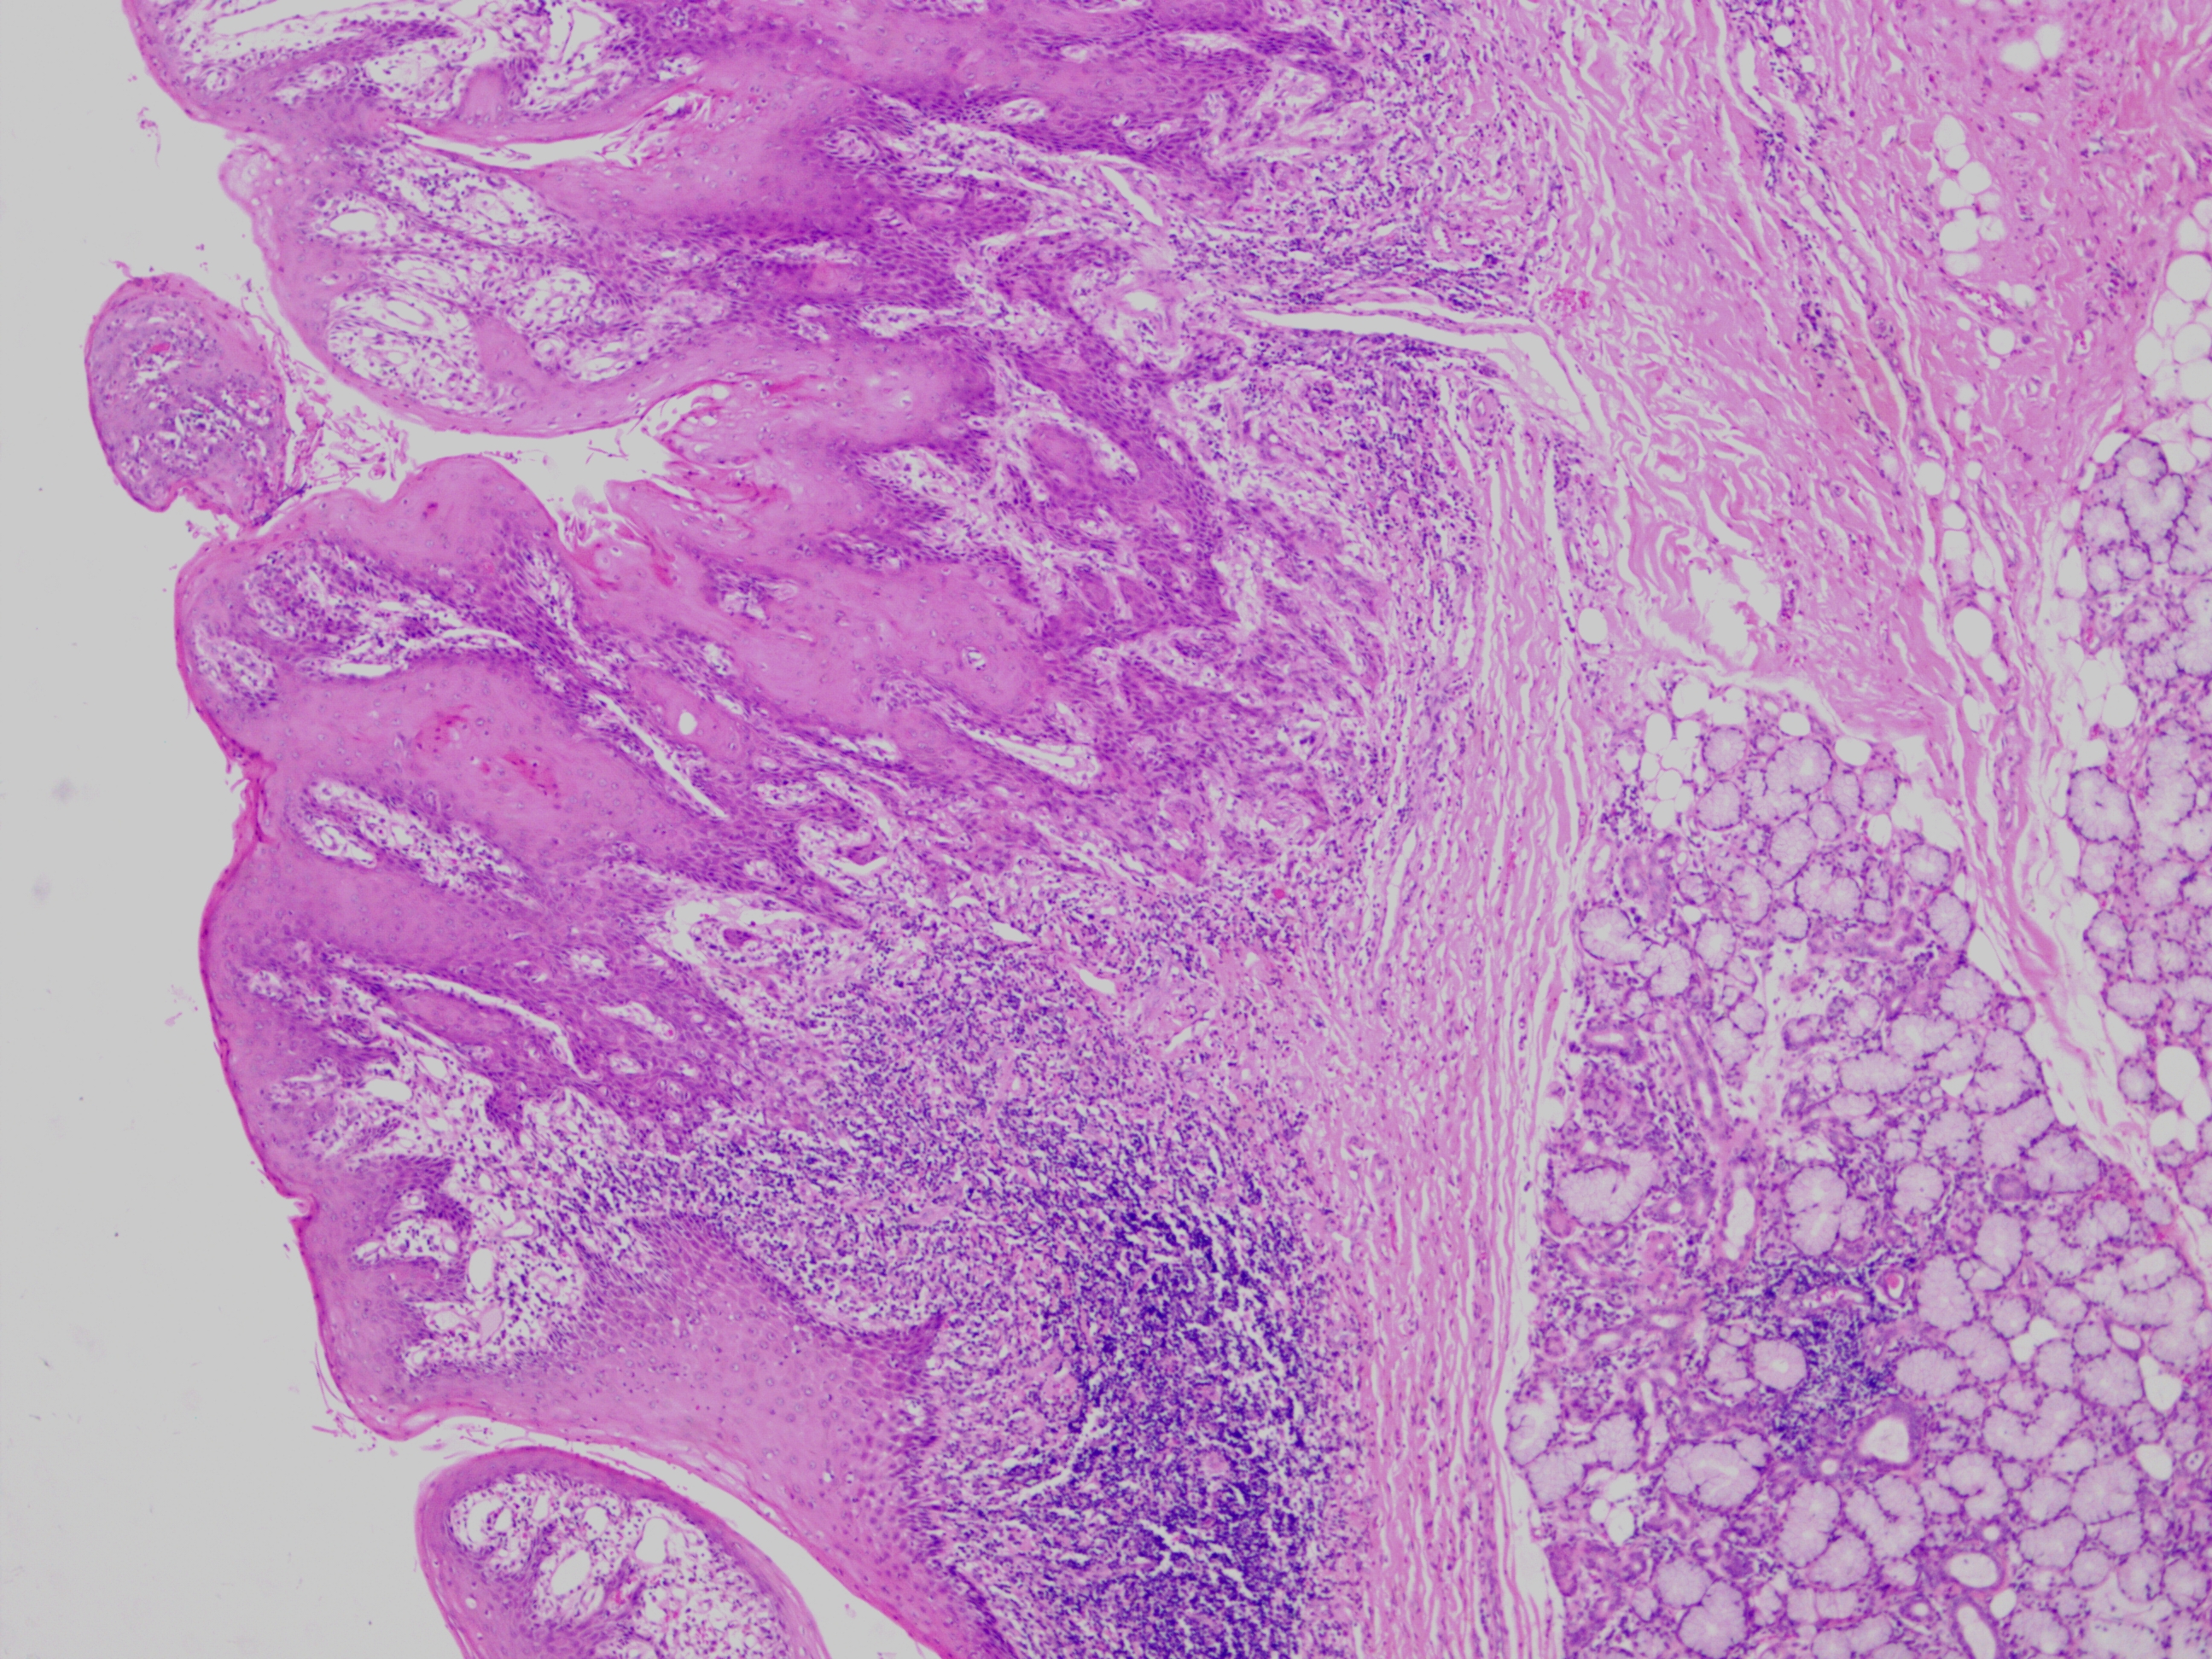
Above: 4x objective.
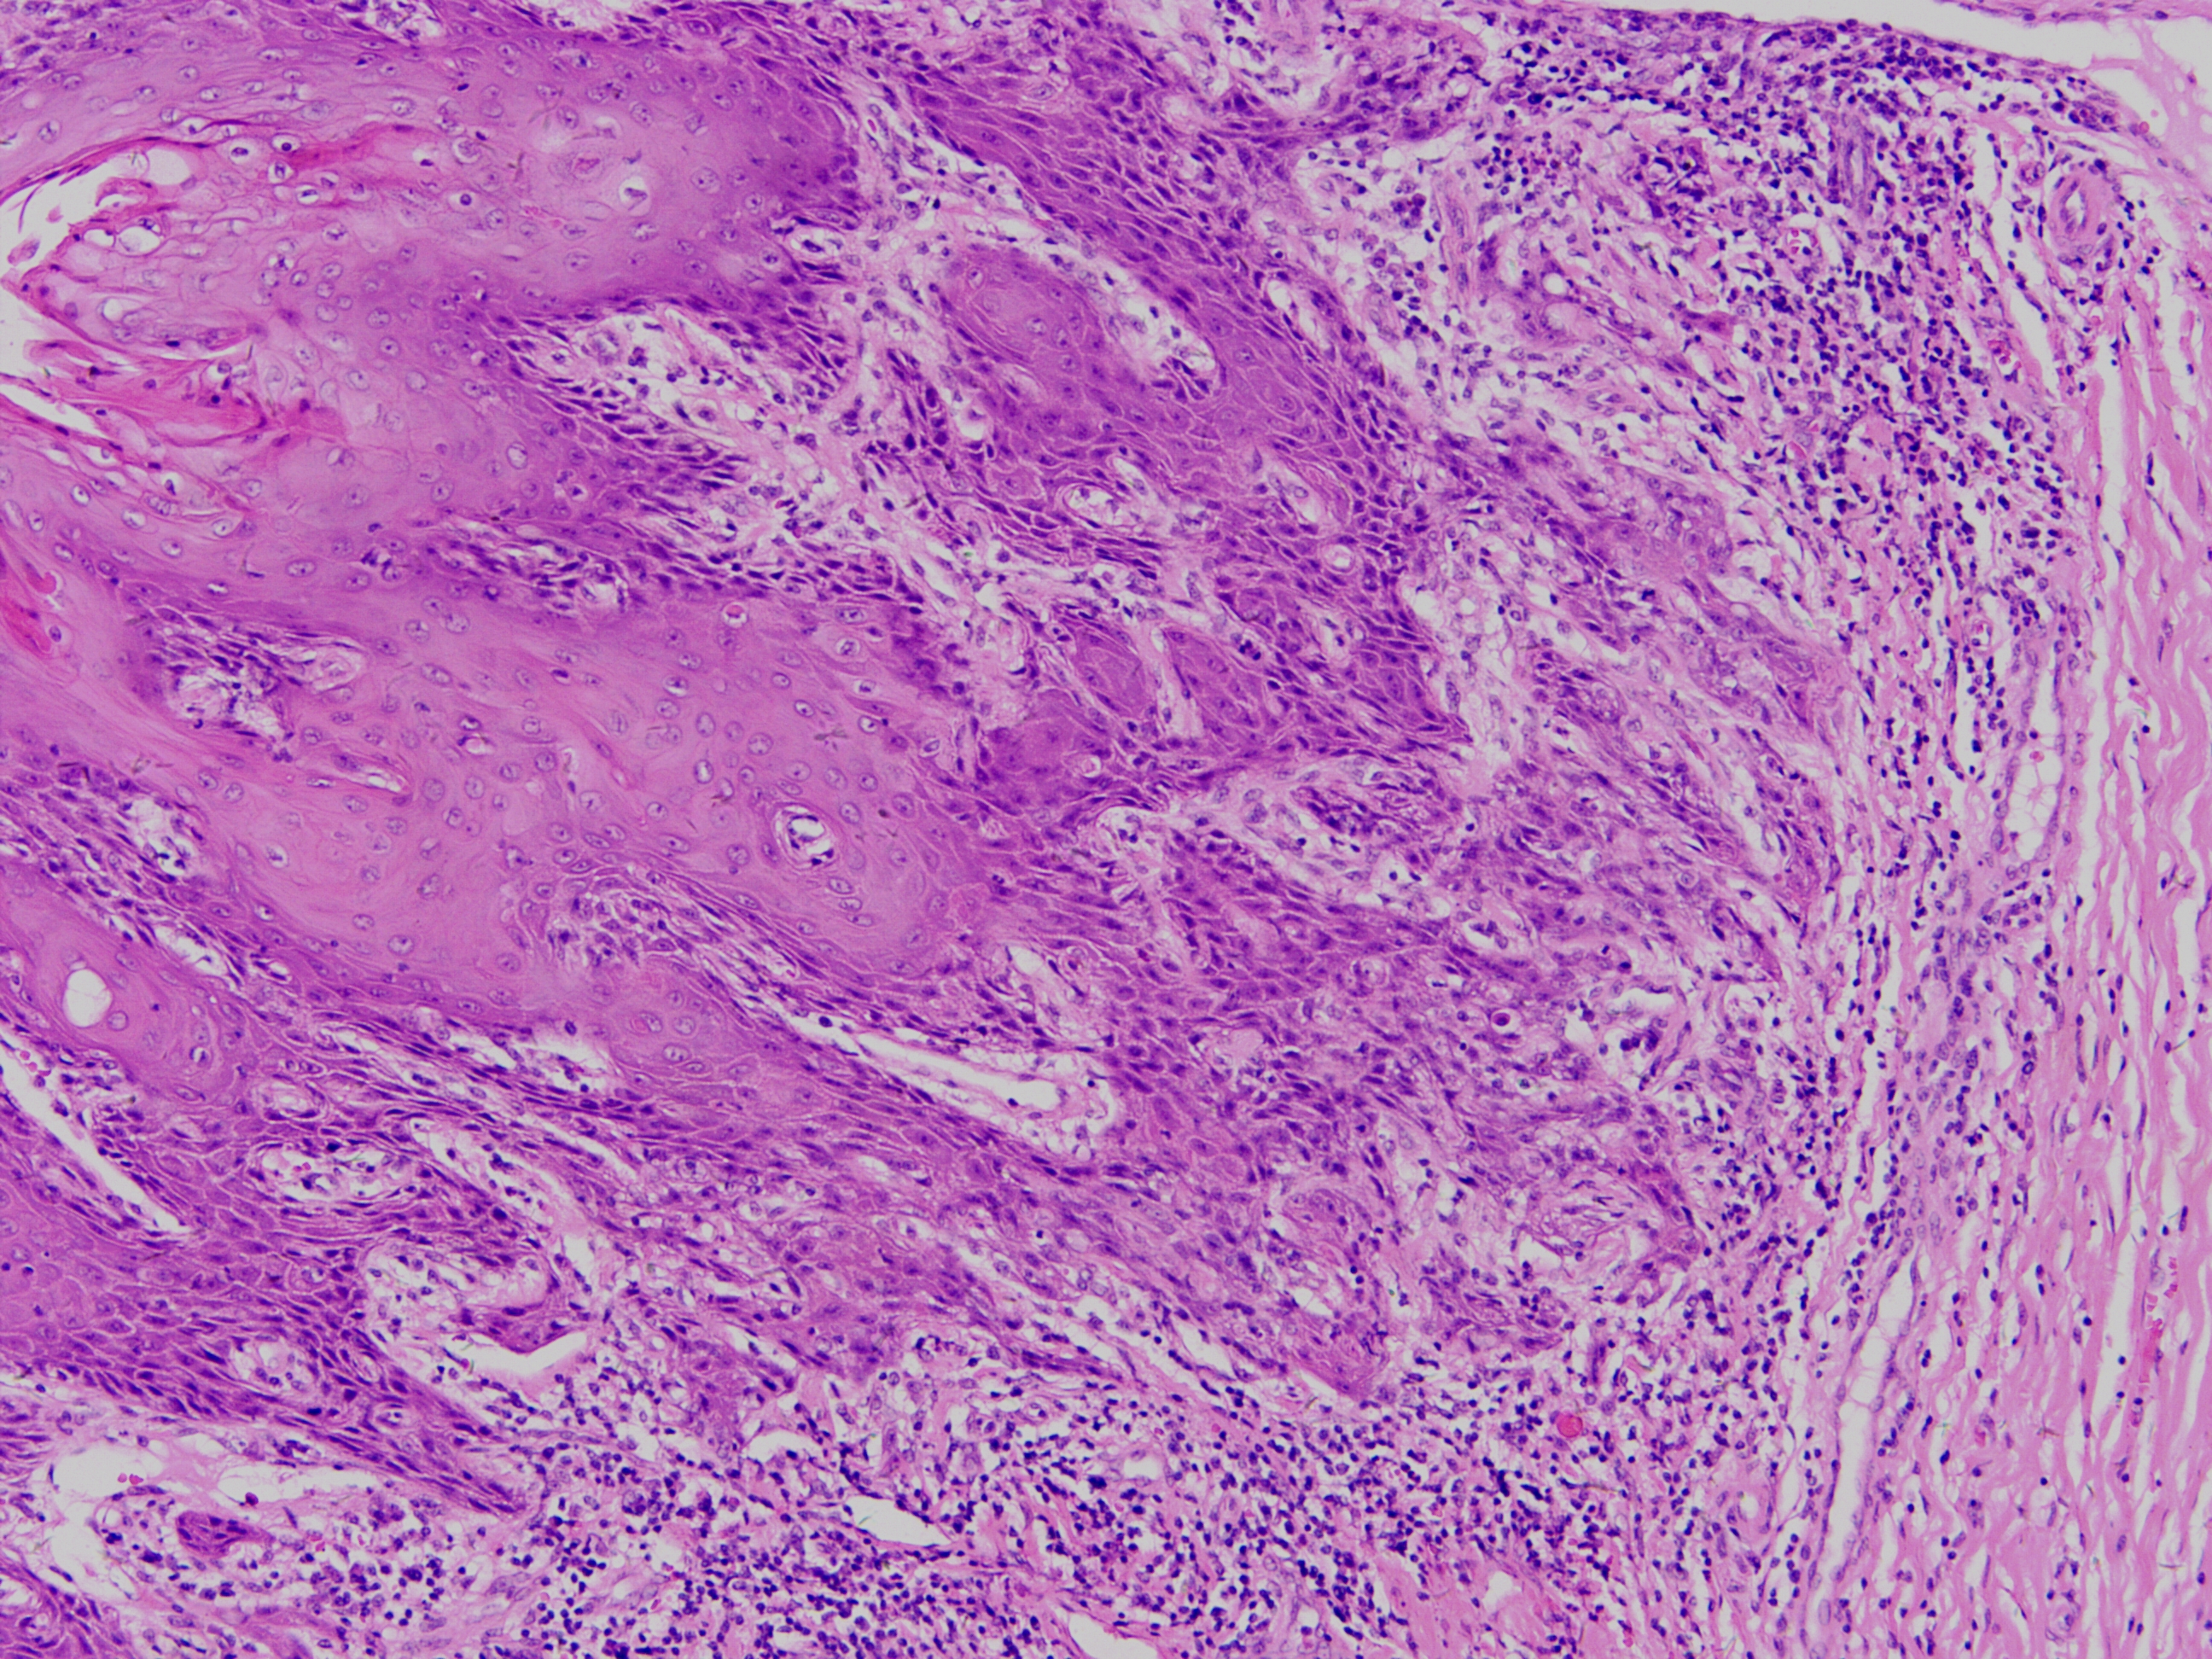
Above: 10x objective.
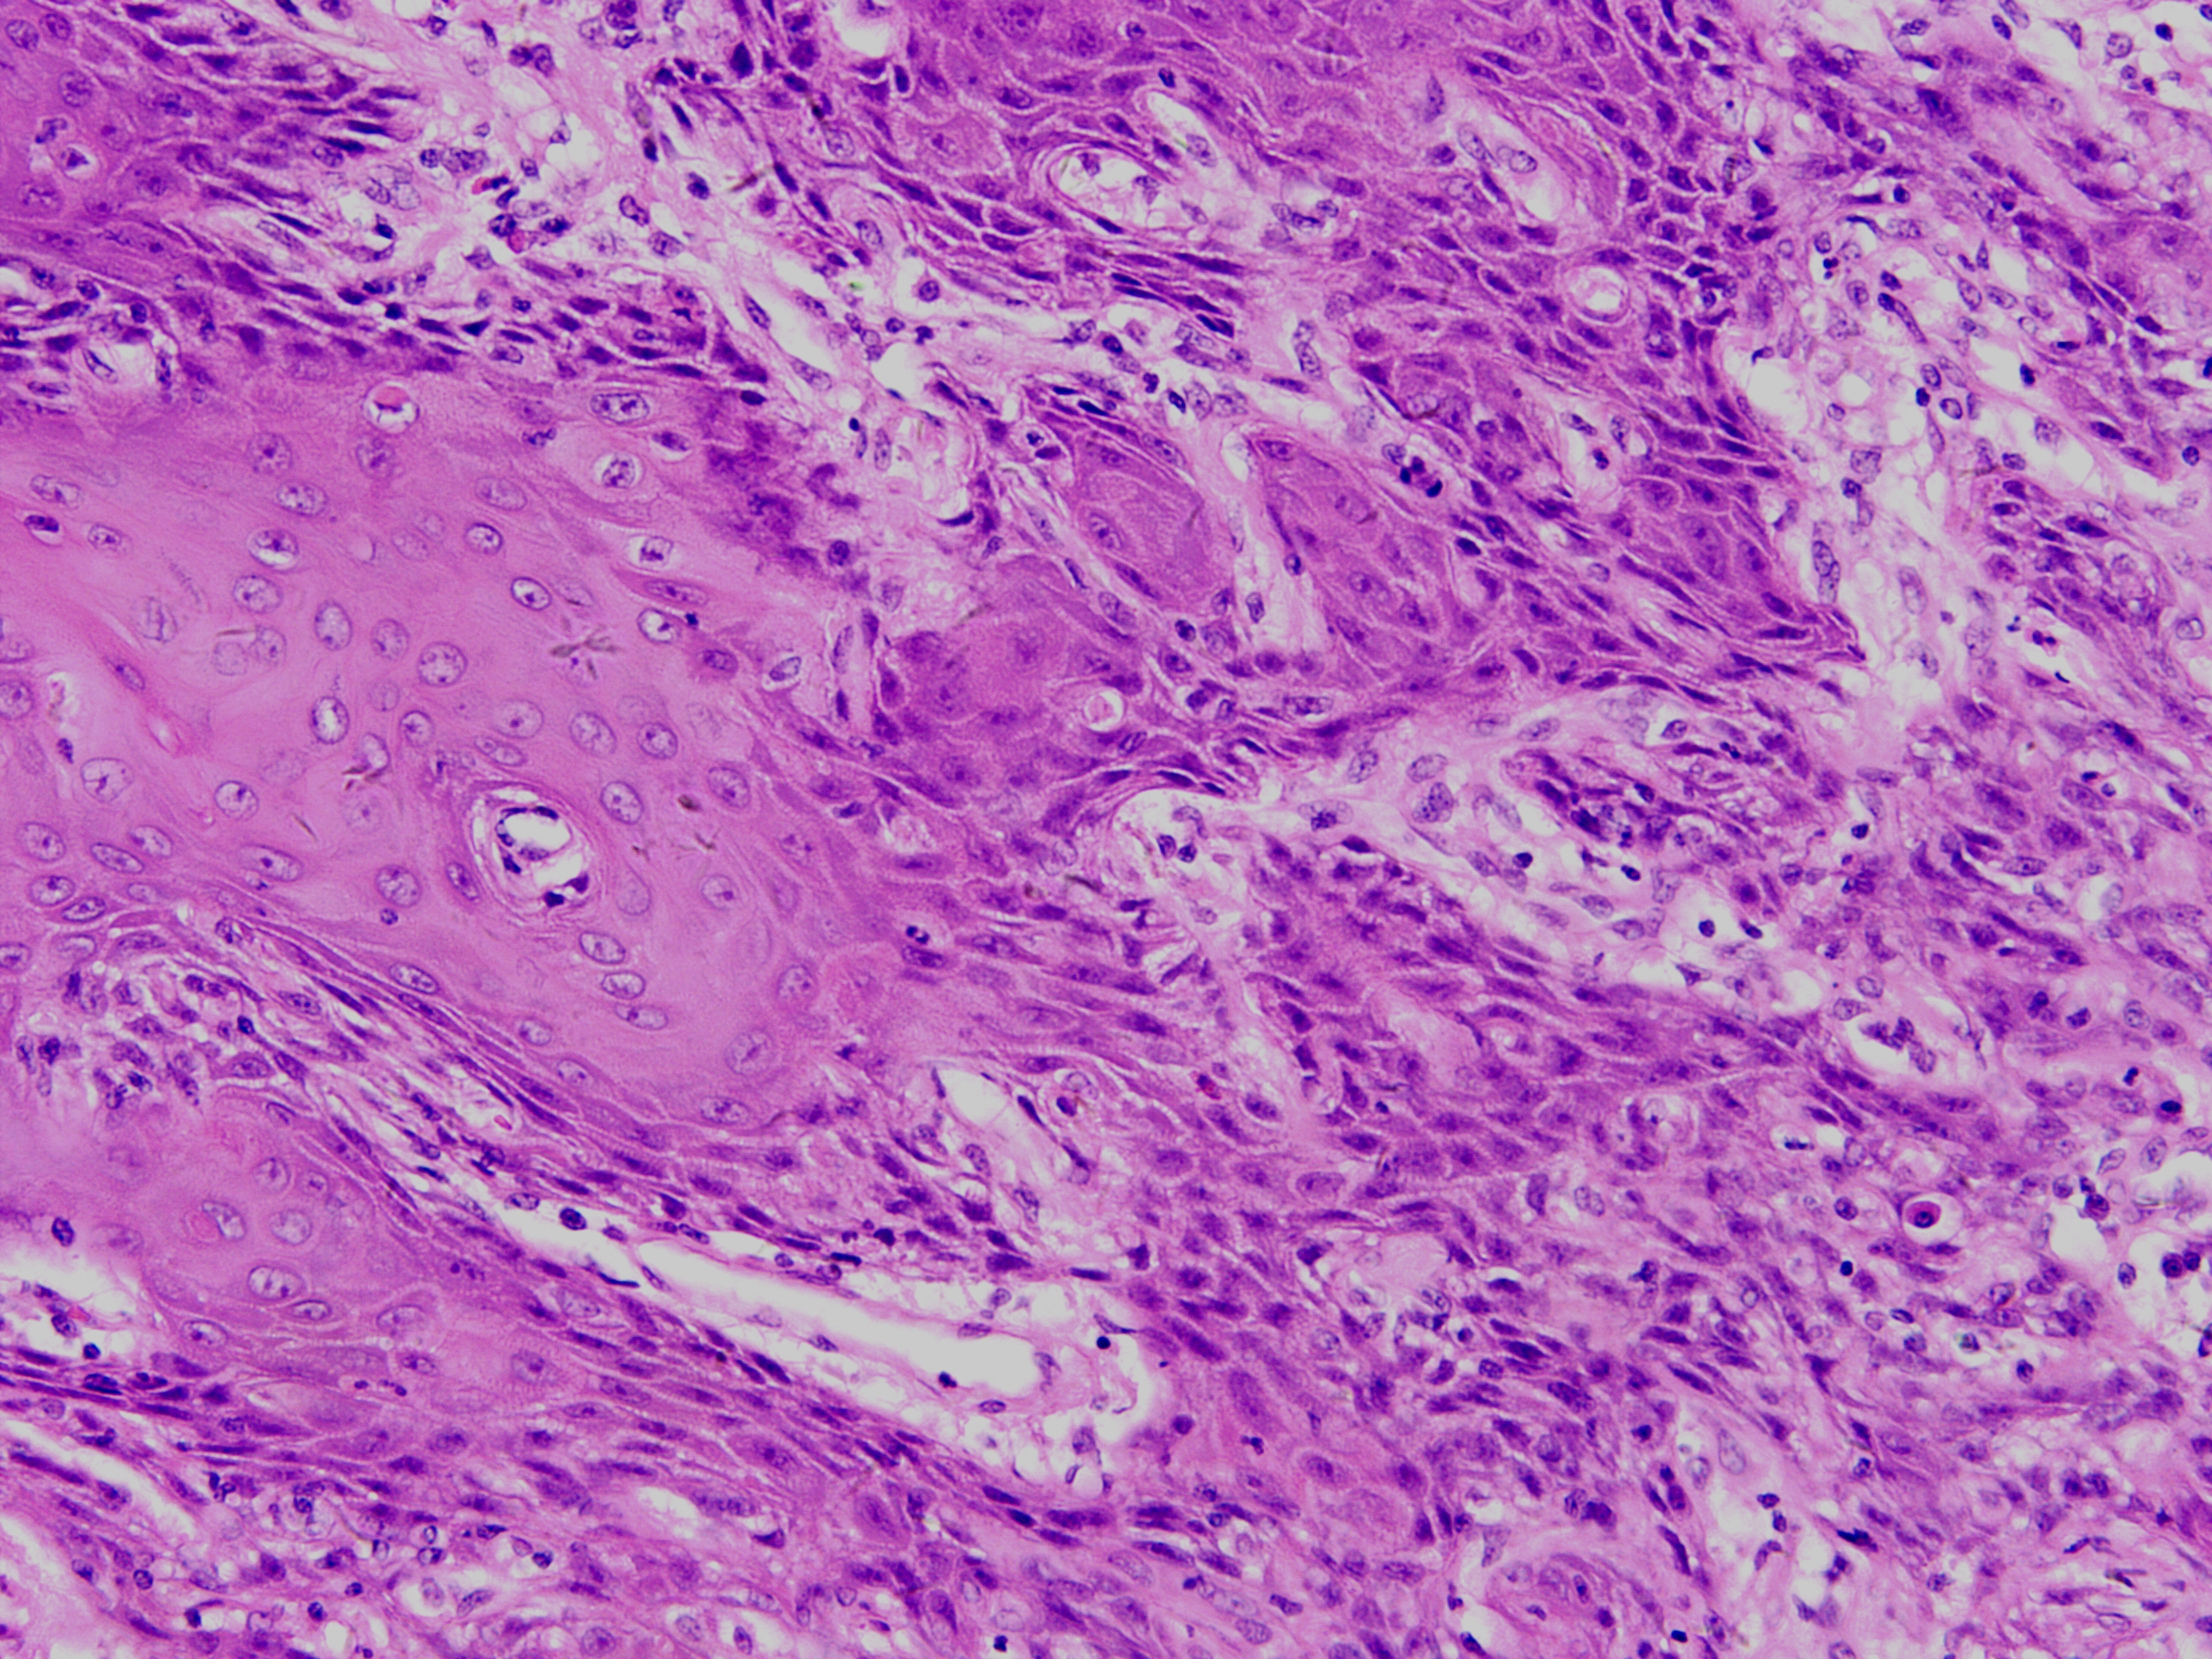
Above: 20x objective.
Histology of a lesion of the gingiva or jaw (H&E). The pathologist photographed the lesion.
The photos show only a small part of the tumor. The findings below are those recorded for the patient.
The patient's tumor was reported as squamous cell carcinoma, well differentiated. No evidence of intravascular tumor emboli, perineural invasion or lymph node metastasis is recorded. The record gives the resection margin as negative.